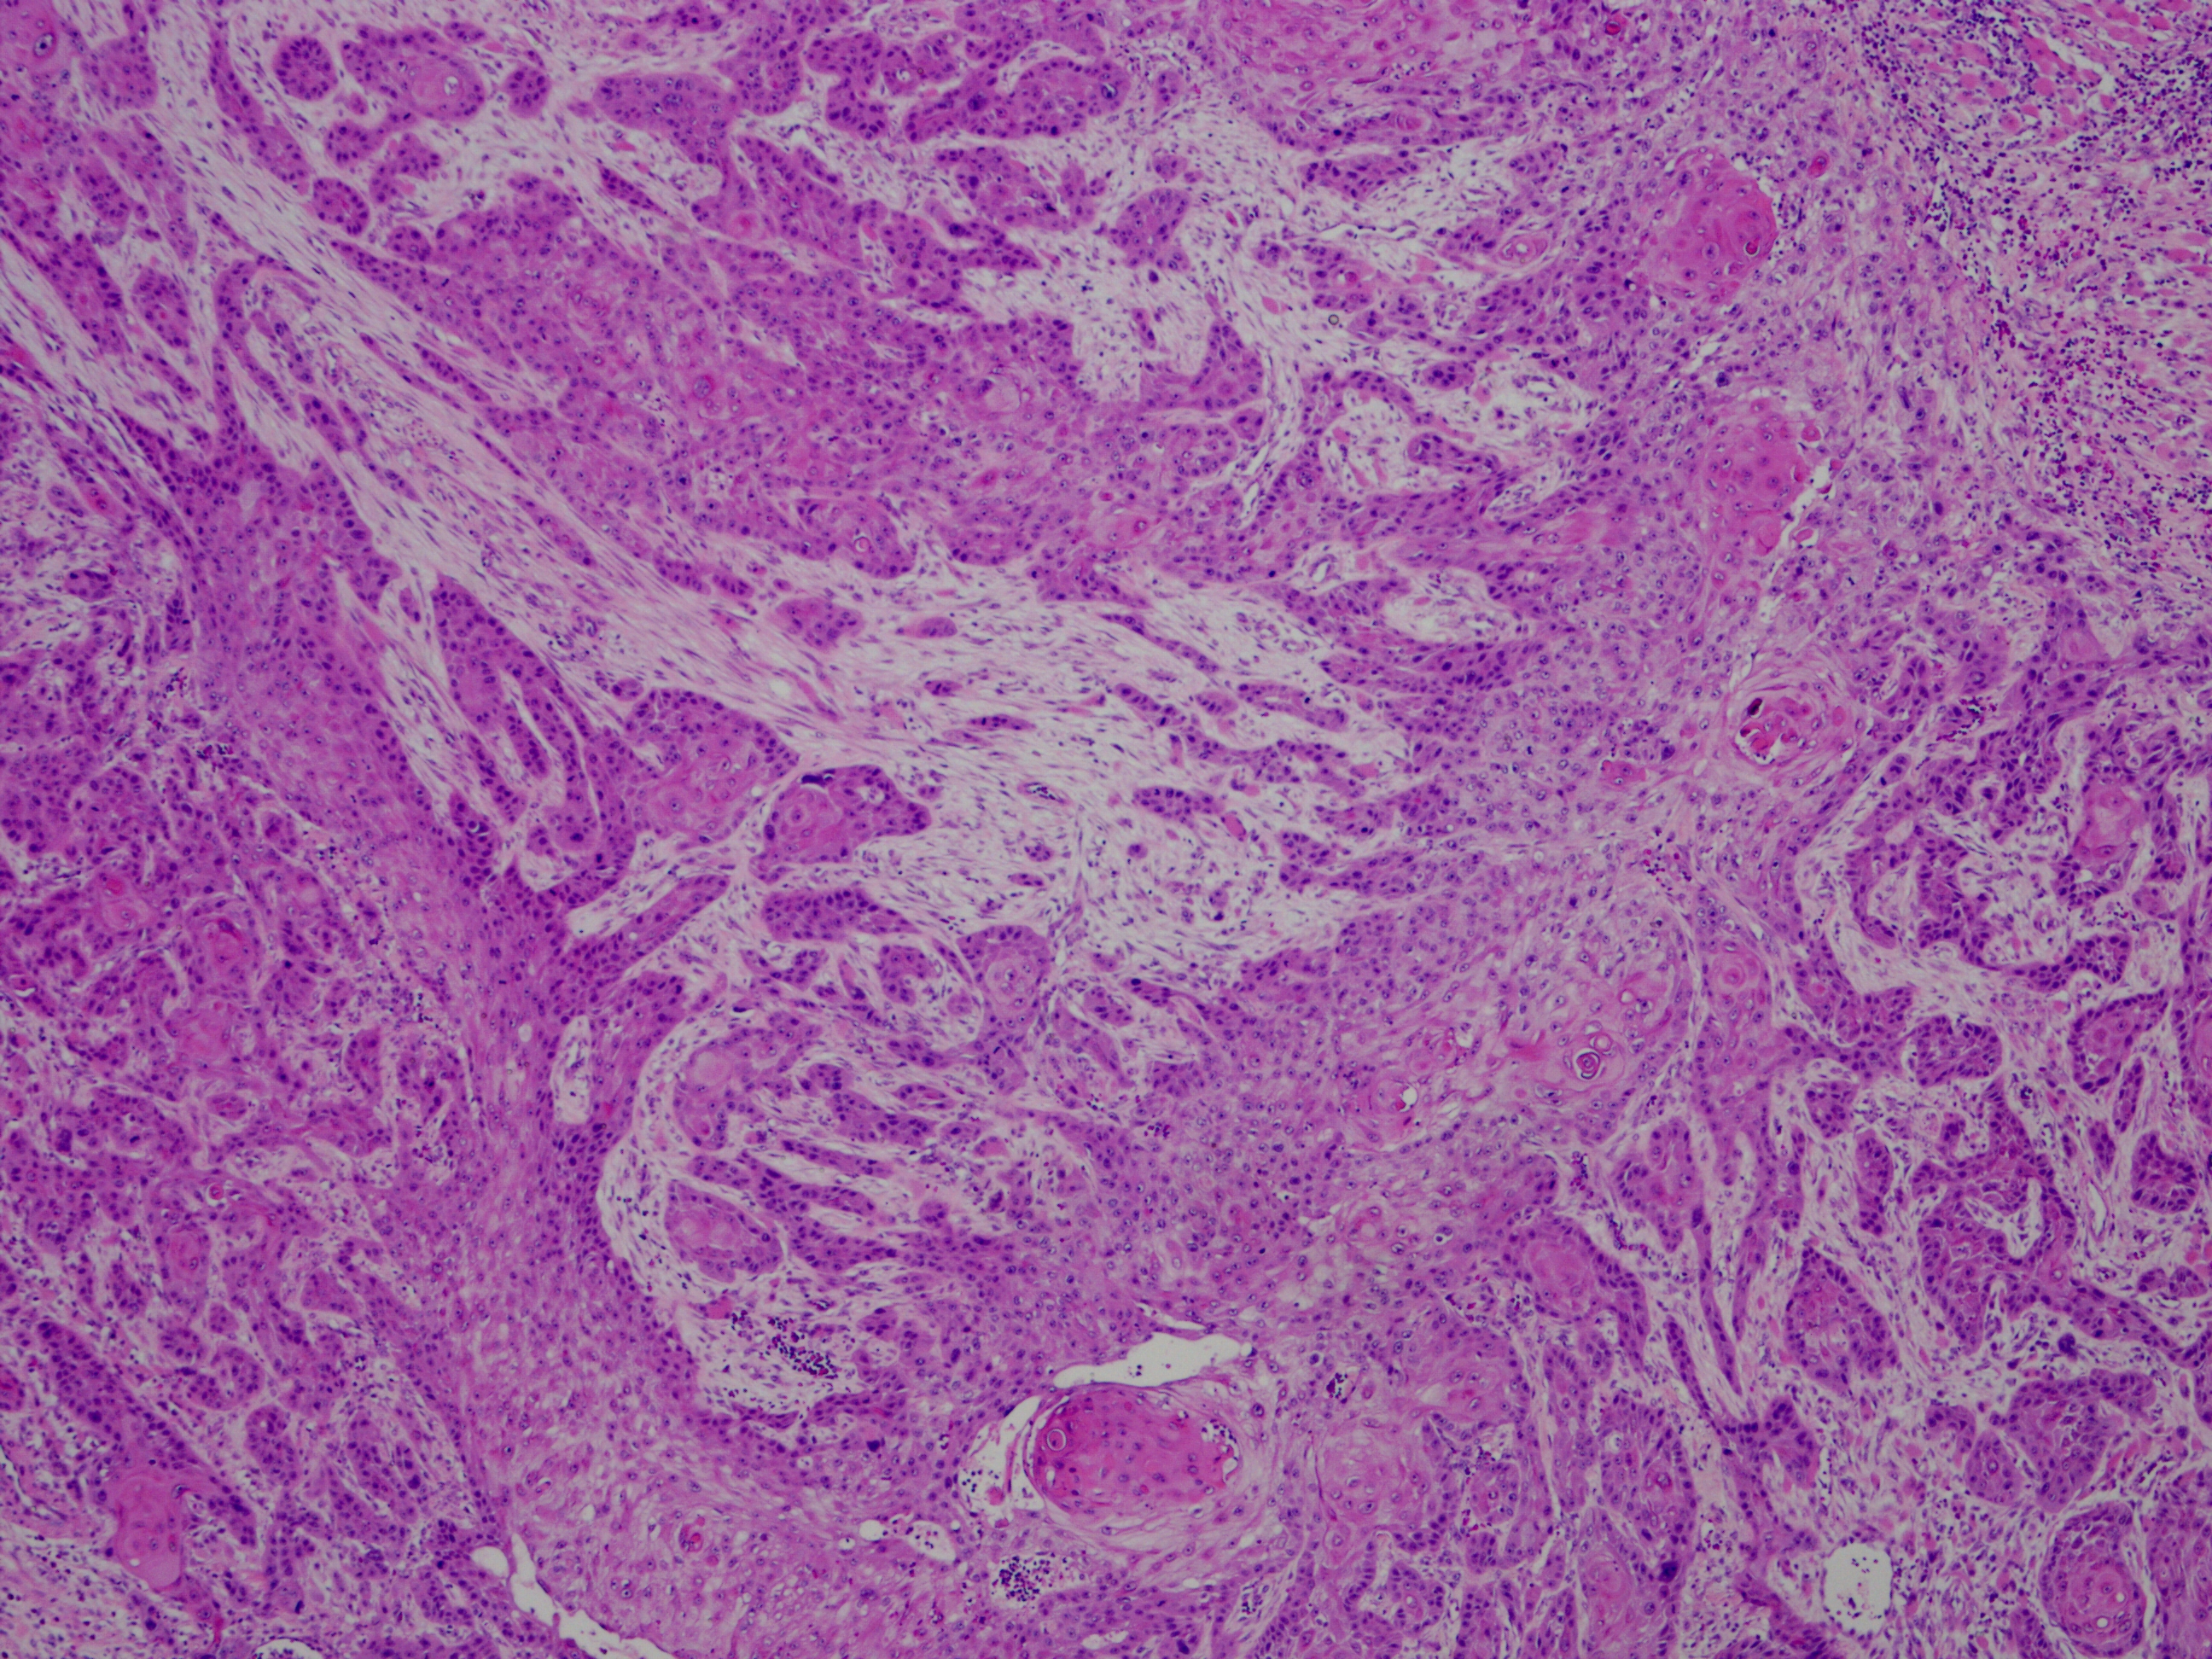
(H&E, original magnification ×40)
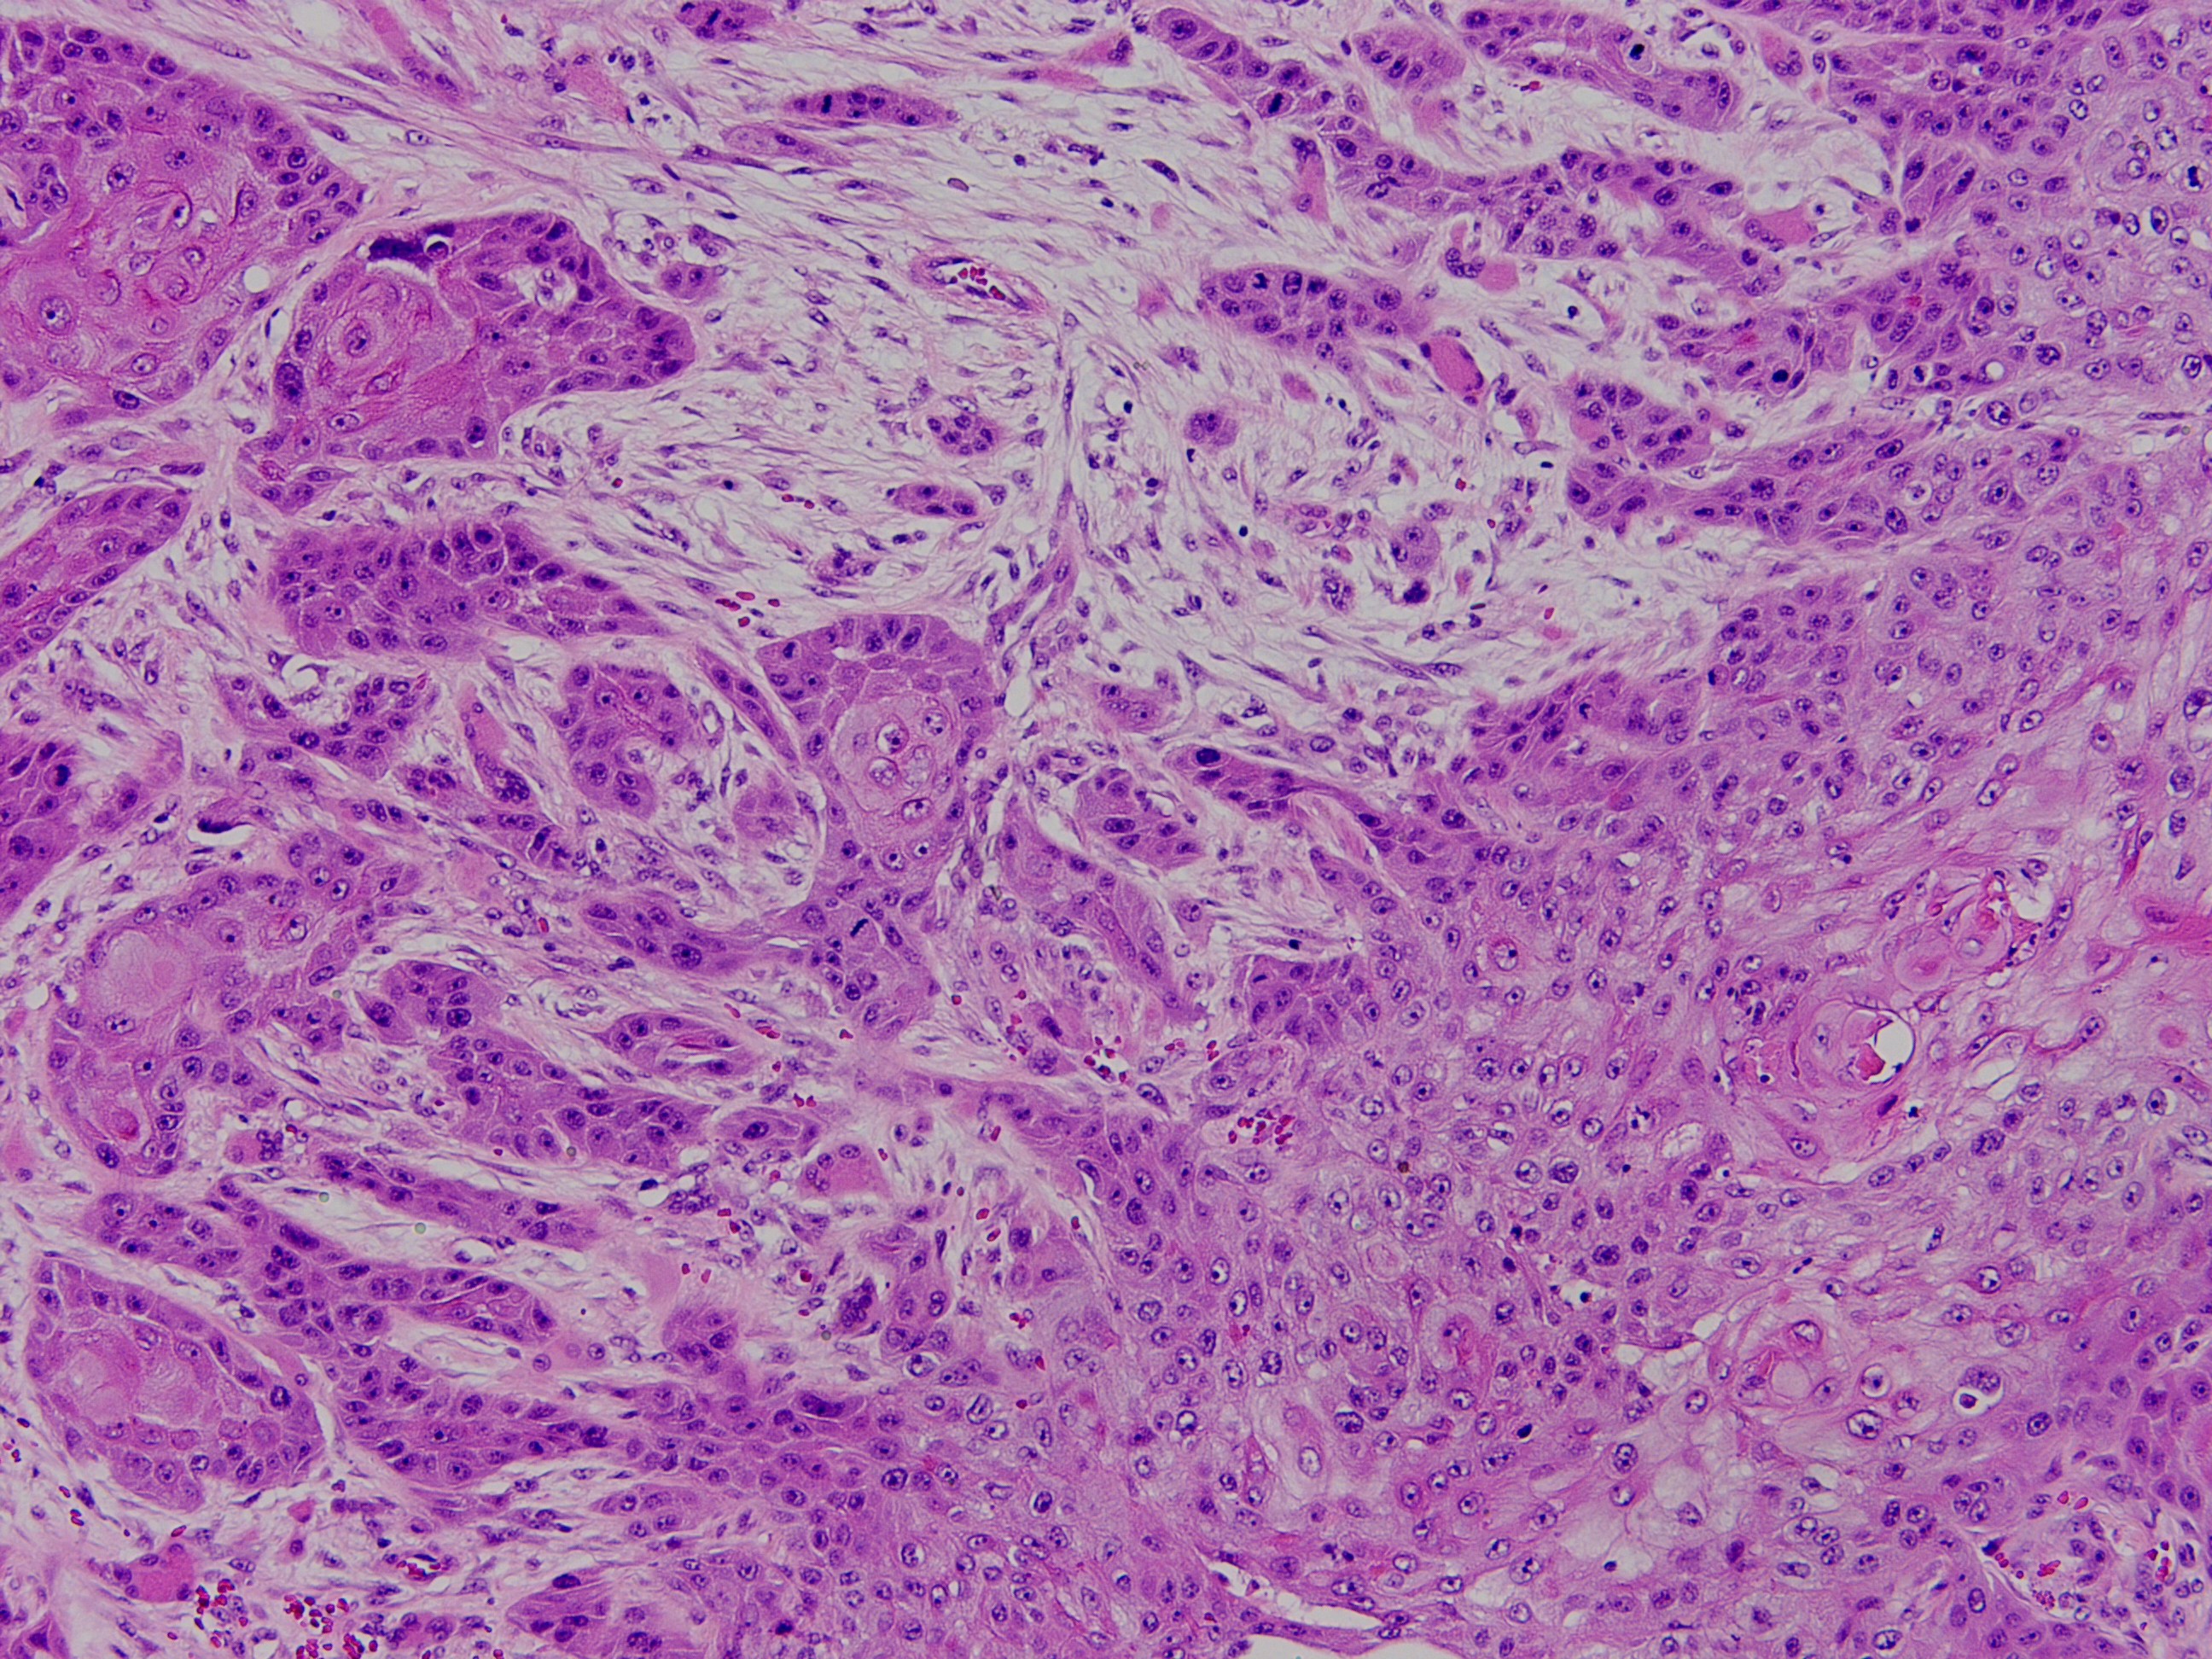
(H&E, original magnification ×100)
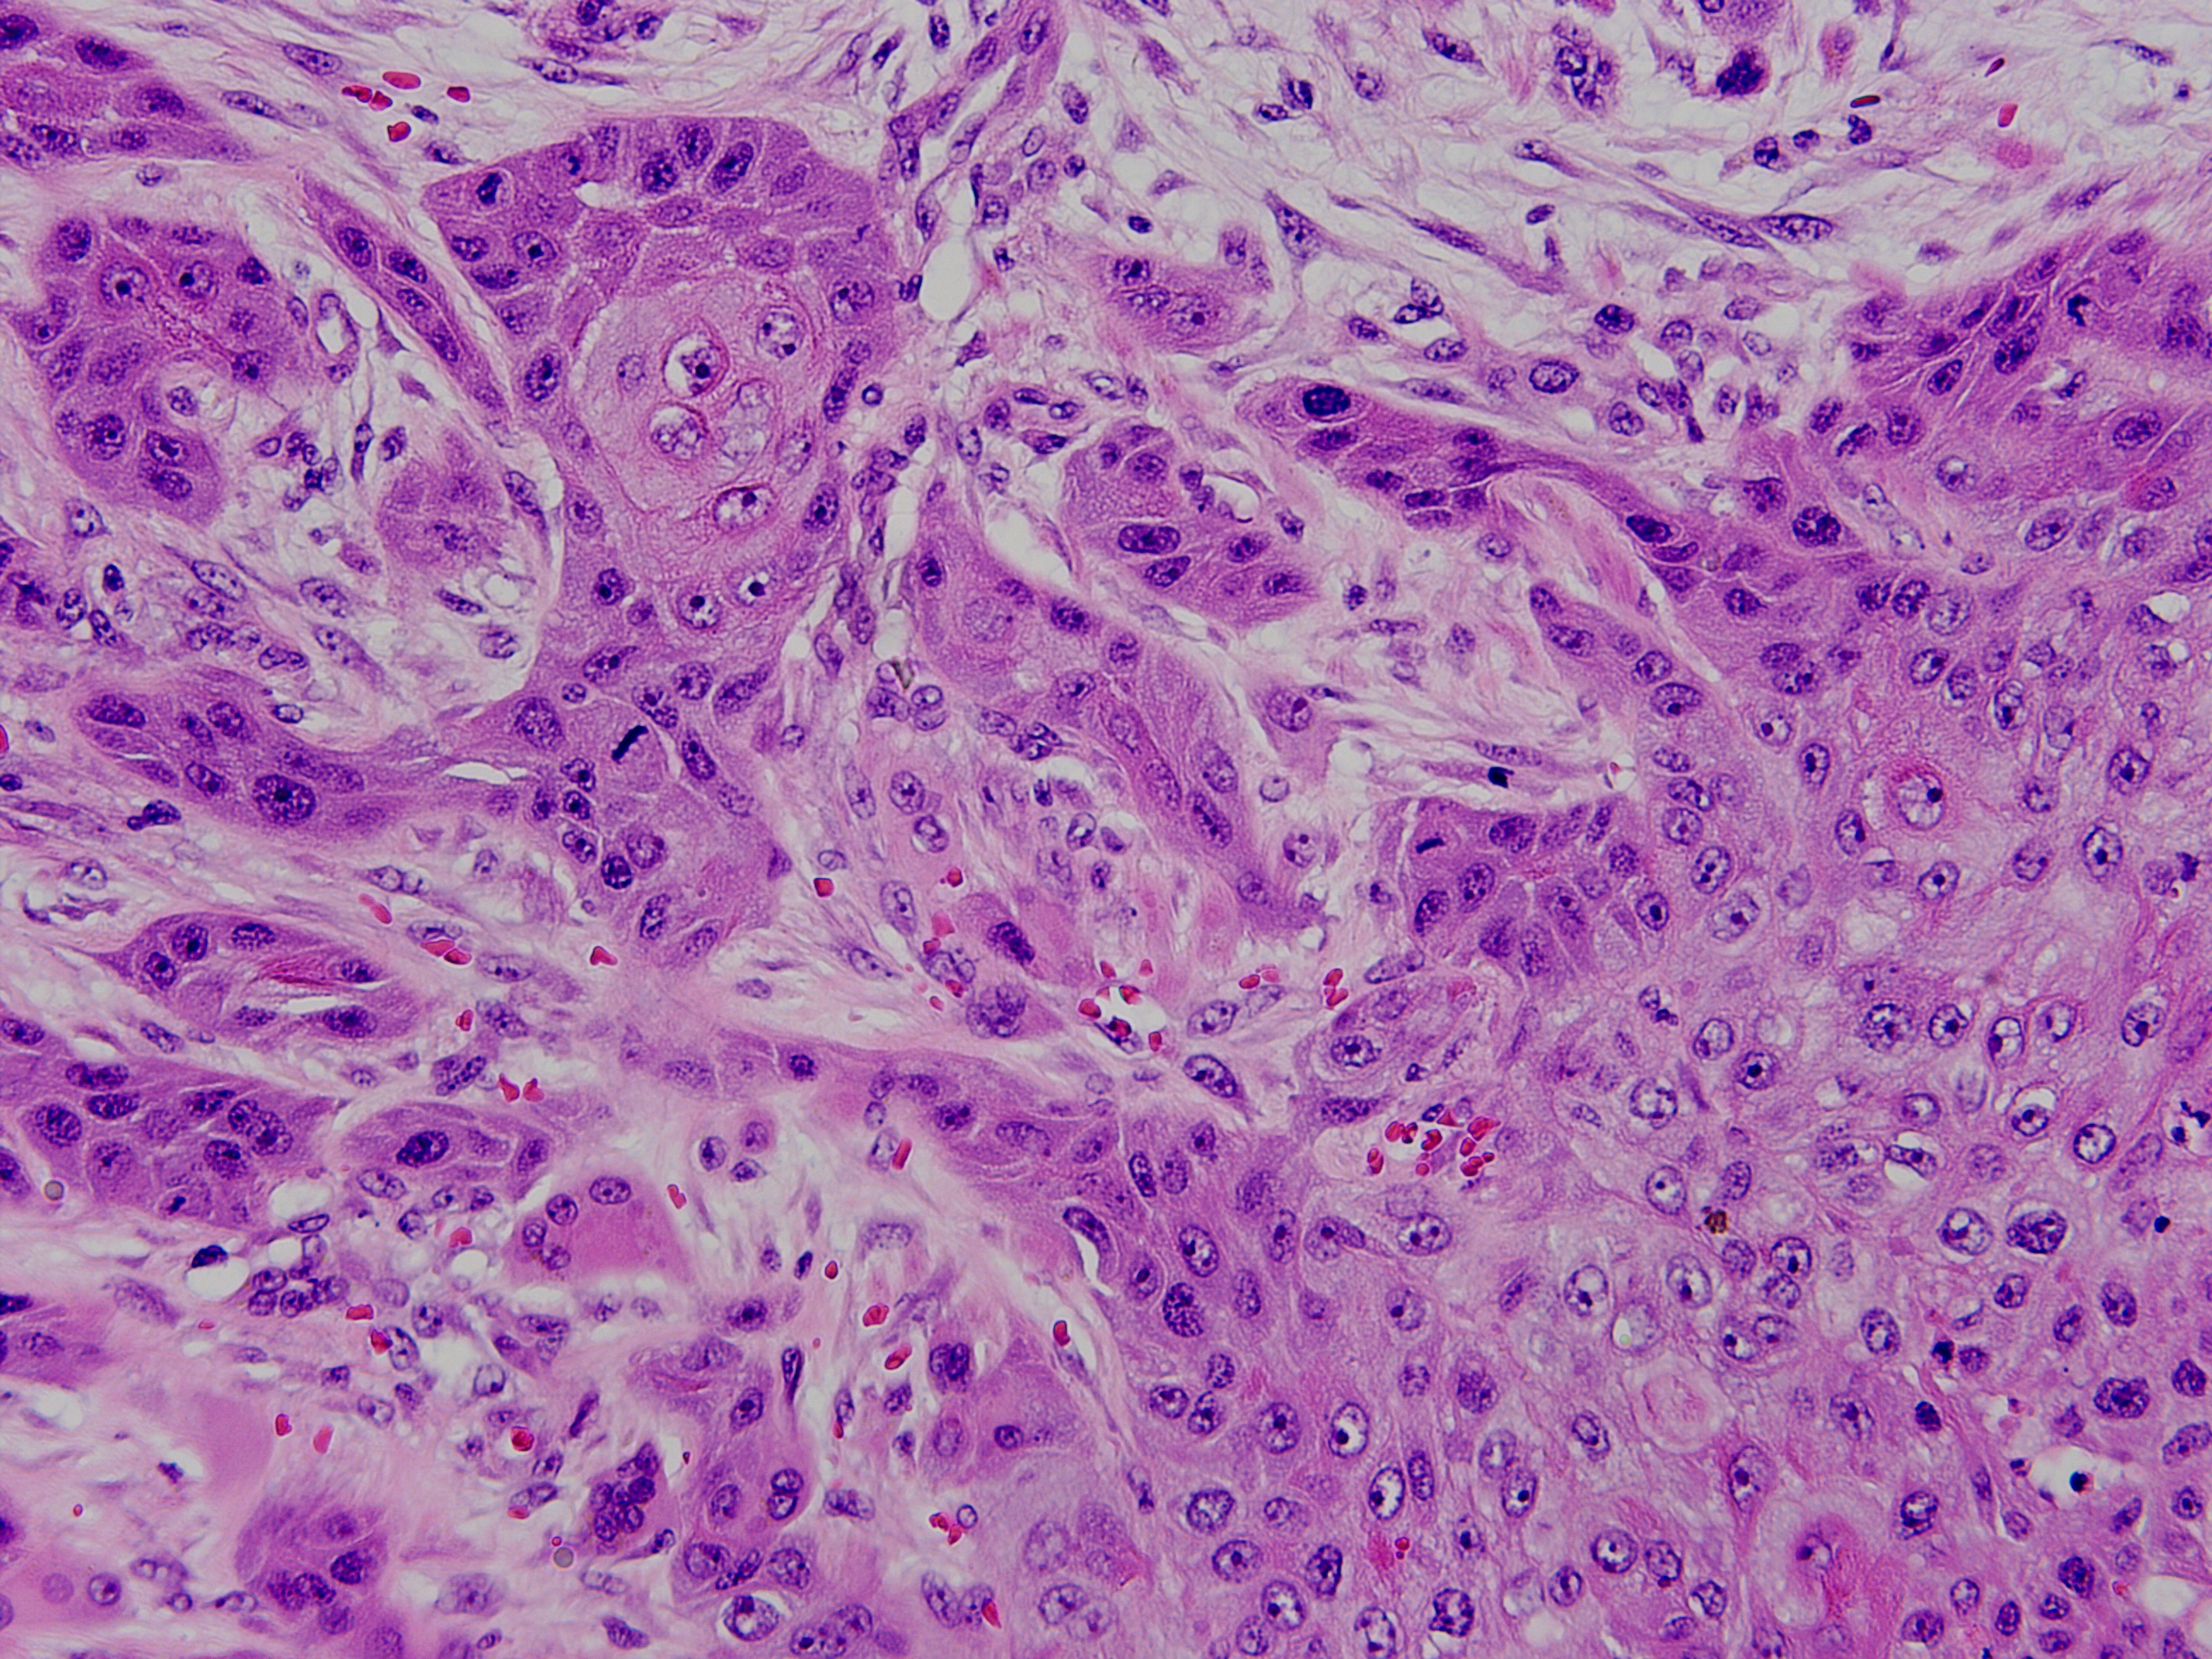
(H&E, original magnification ×200)
Paraffin section from the gingiva or jaw, H&E: three microscope photos from the core of the tumor.
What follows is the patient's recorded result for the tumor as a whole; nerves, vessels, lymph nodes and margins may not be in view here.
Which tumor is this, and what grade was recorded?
Squamous cell carcinoma, moderately differentiated.
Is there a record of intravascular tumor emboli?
No.
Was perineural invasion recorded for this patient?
Yes, this was recorded.
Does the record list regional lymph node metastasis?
No.
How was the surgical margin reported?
Clear of tumor.